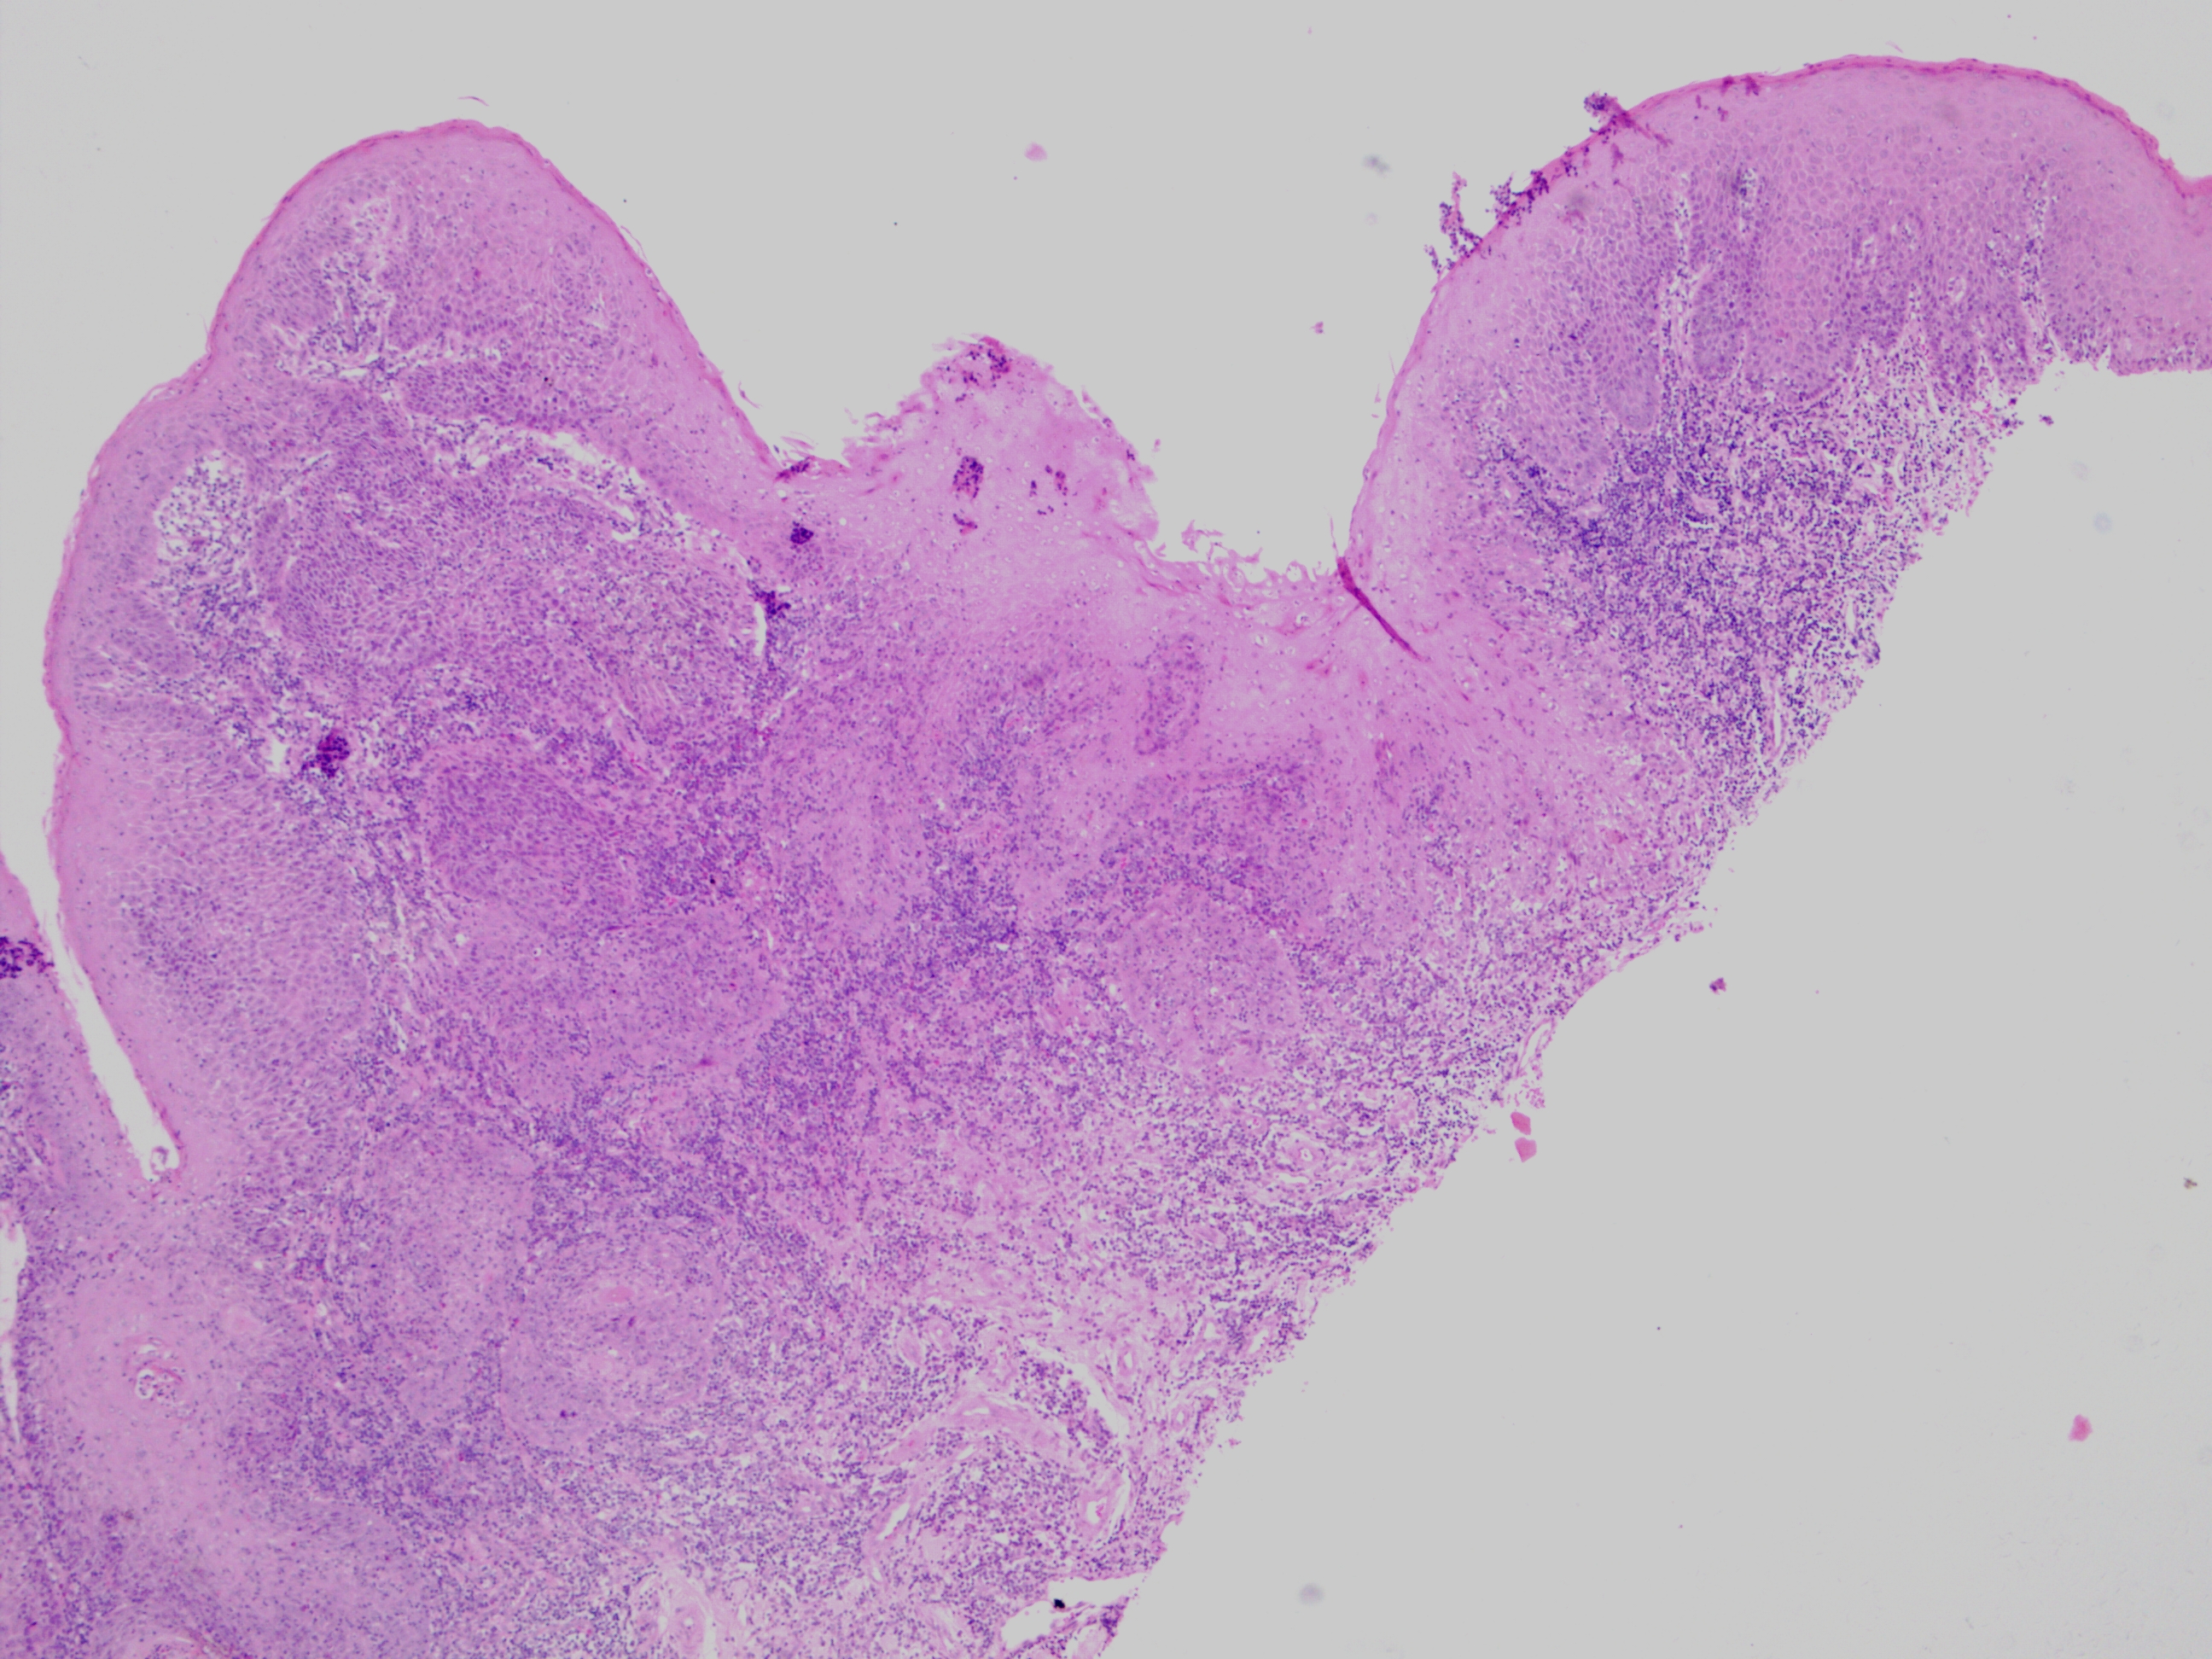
Figure 1. H&E, ×40.
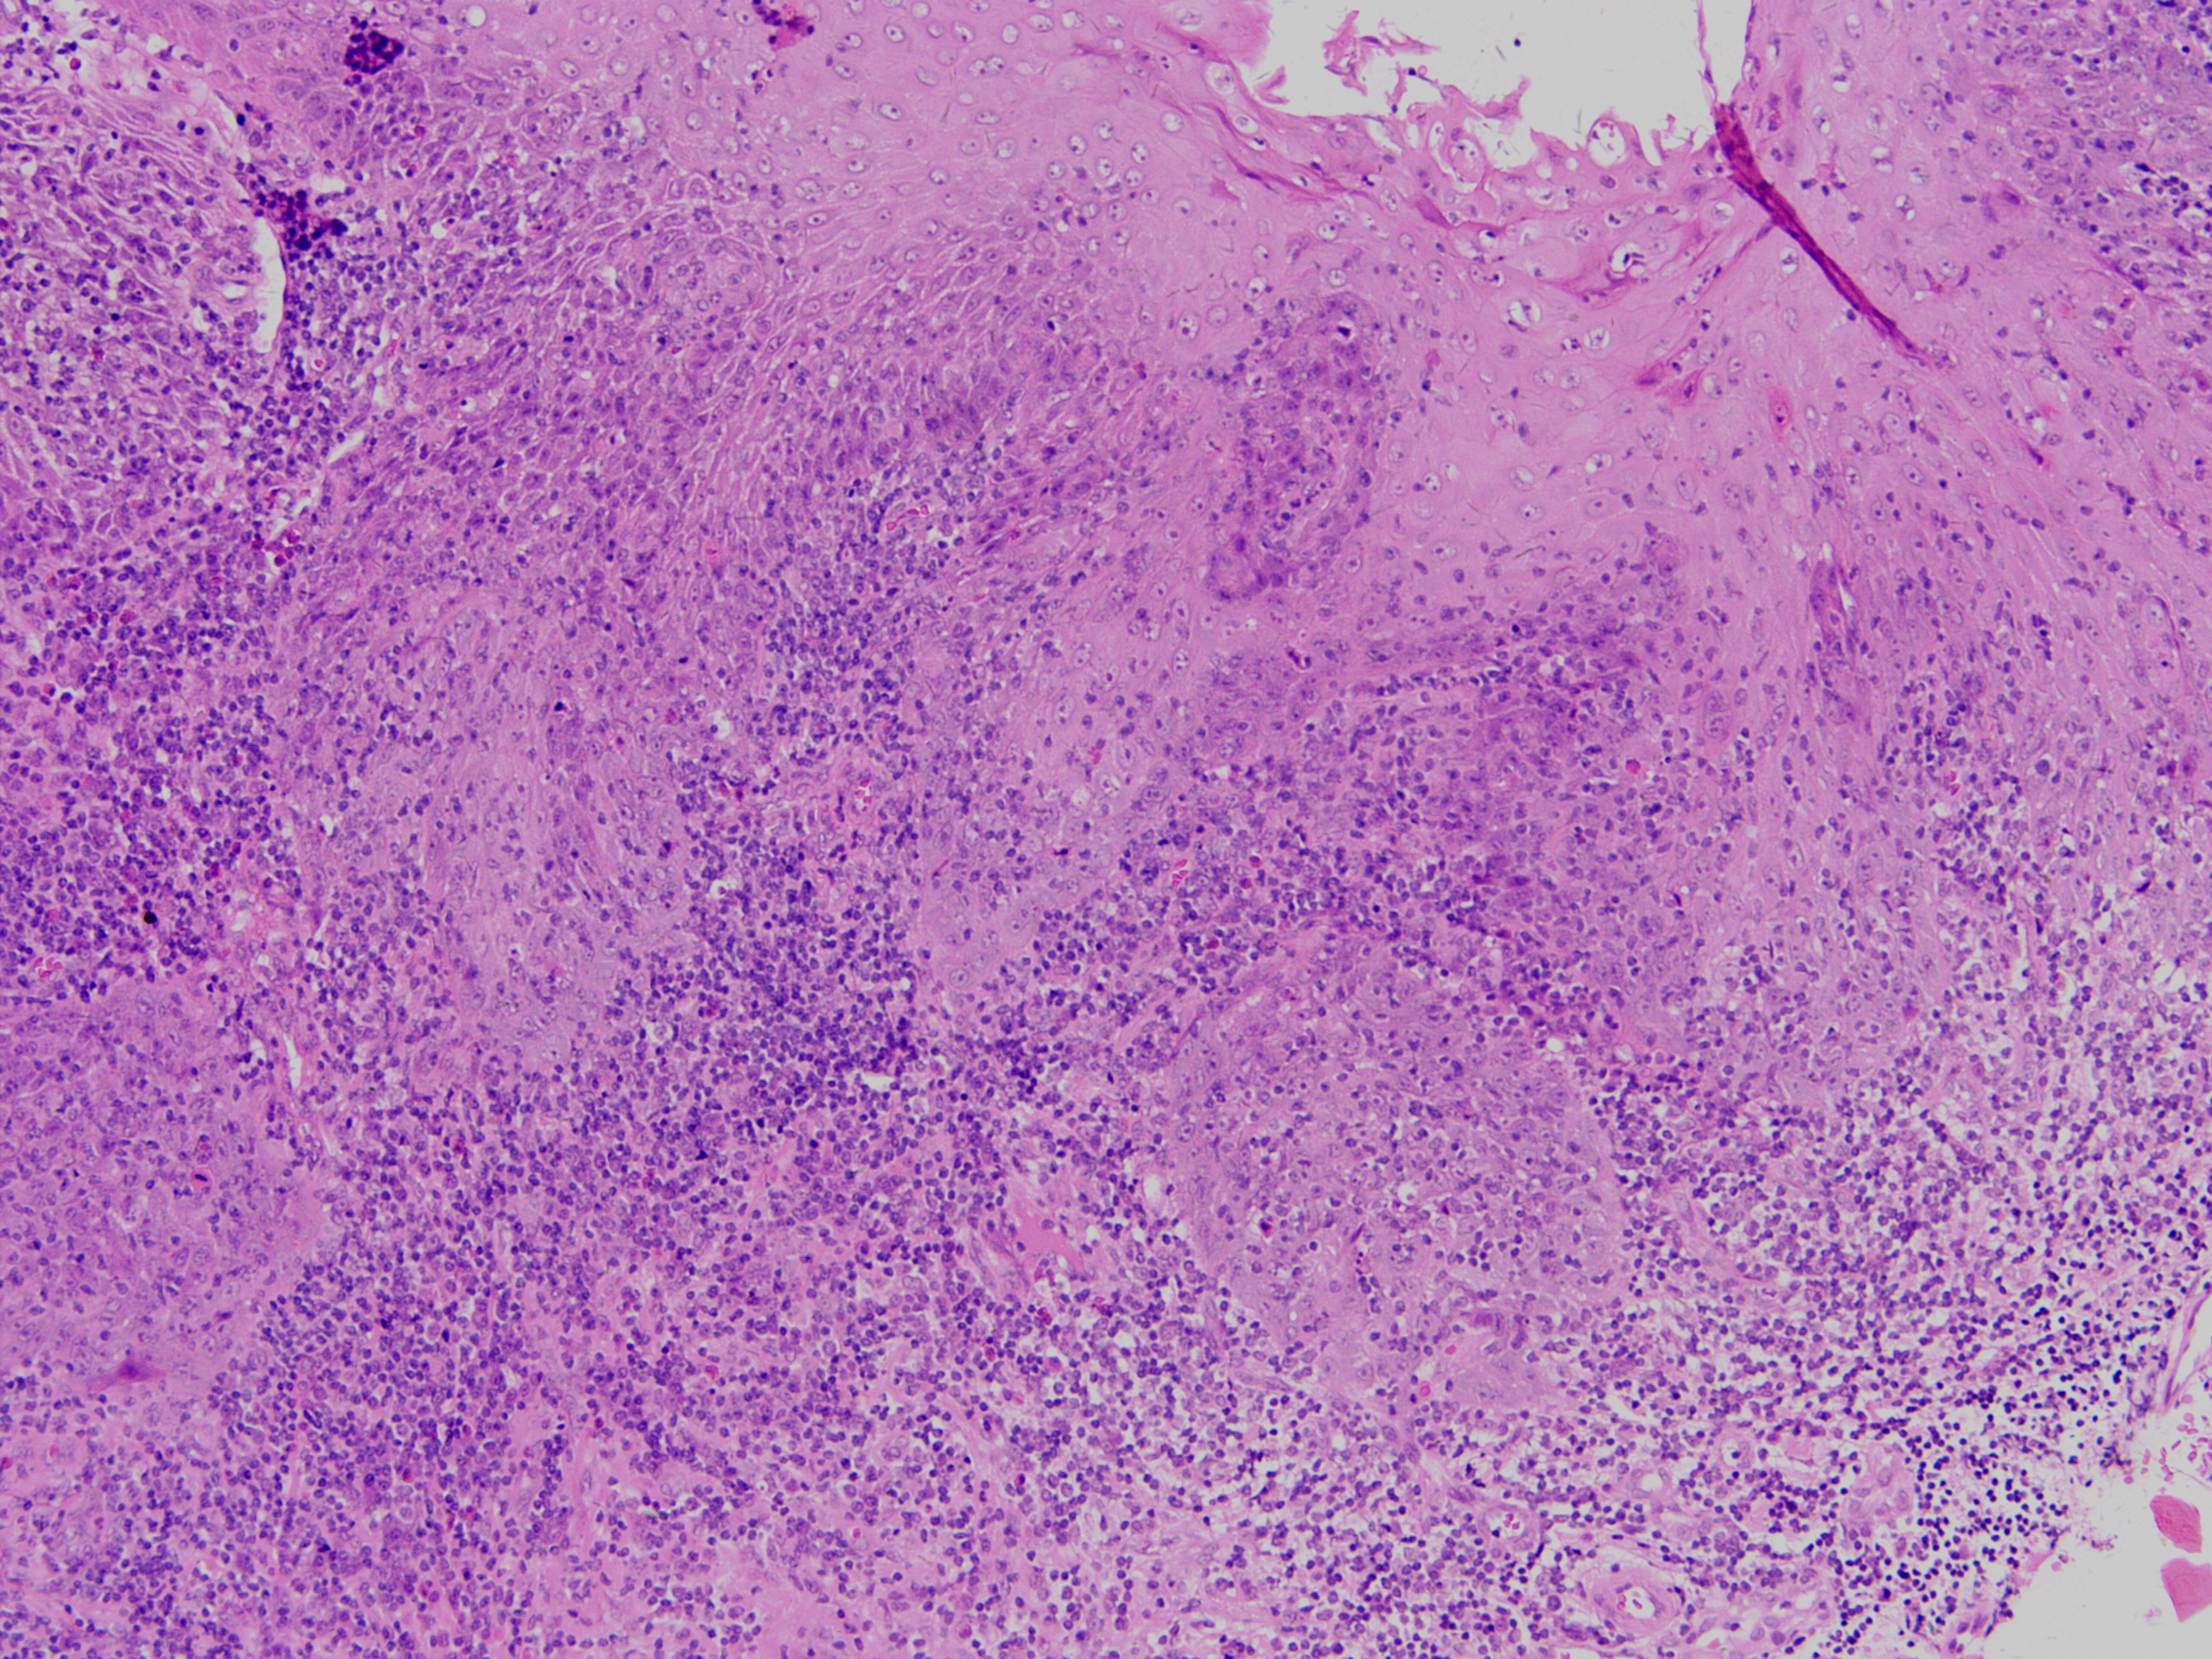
Figure 2. H&E, ×100.
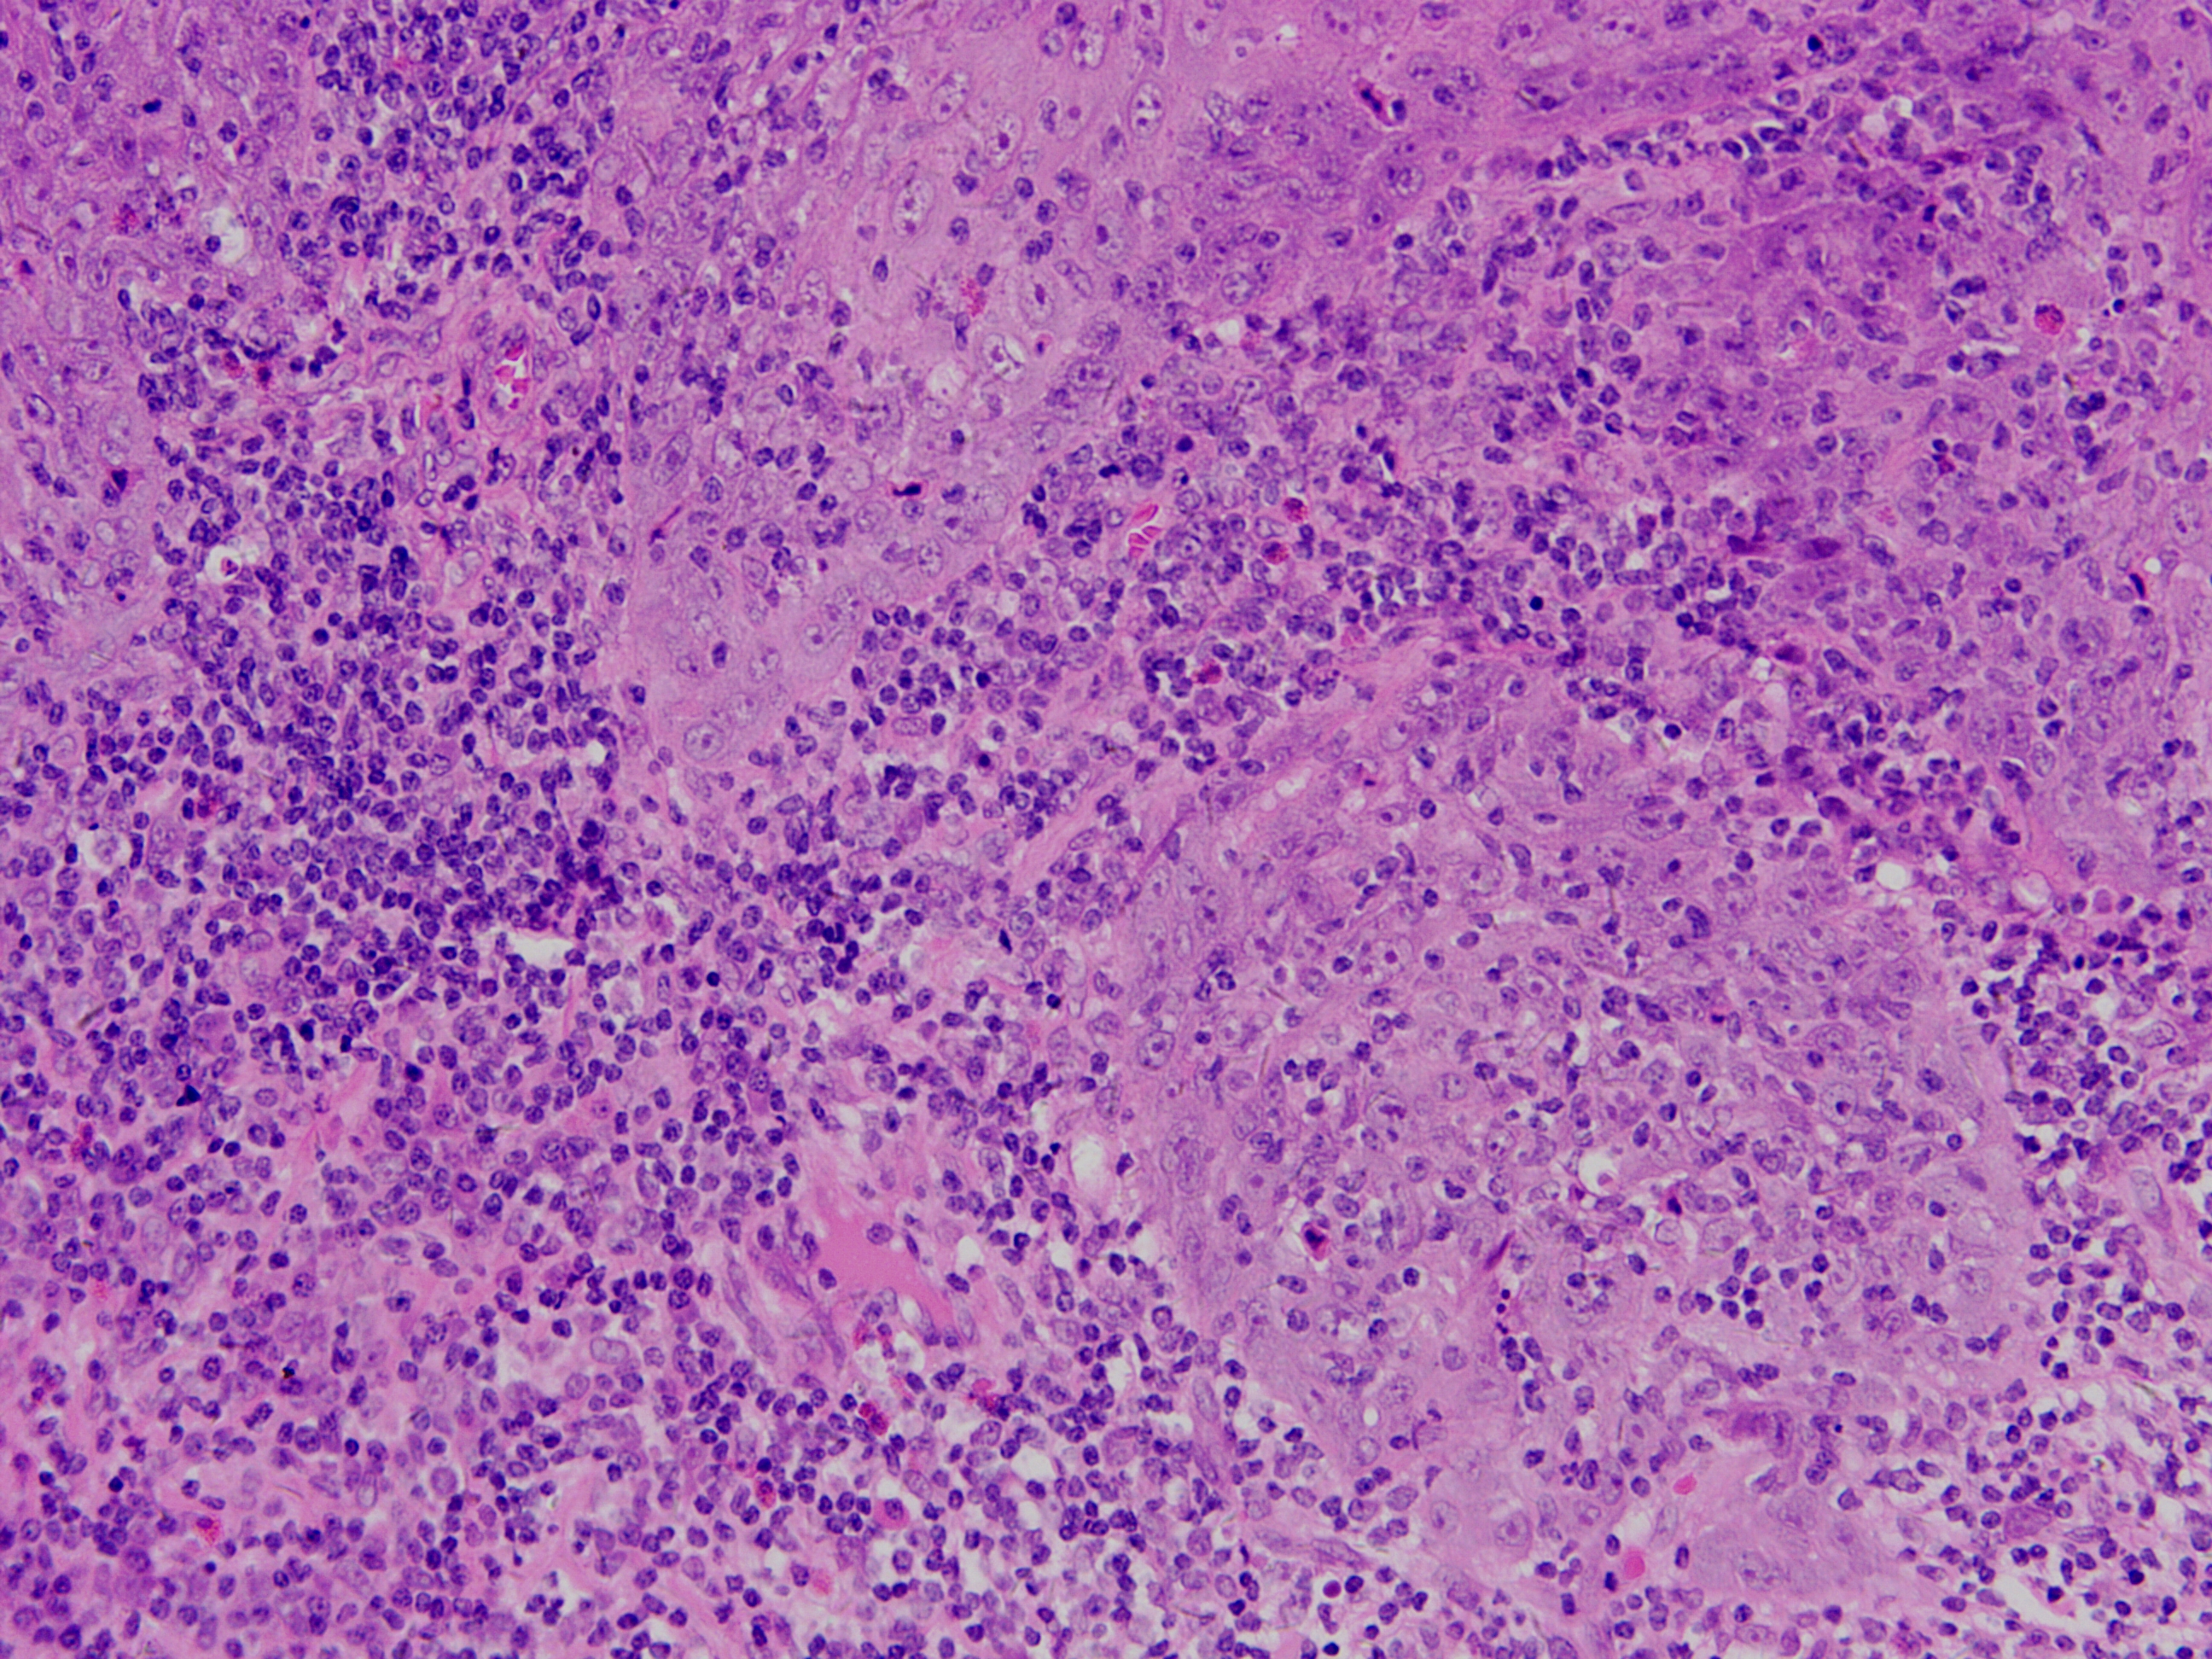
Figure 3. H&E, ×200.
Paraffin section from the tongue, H&E: three microscope photos from the lesion.
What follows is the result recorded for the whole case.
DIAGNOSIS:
Oral squamous cell carcinoma, moderately differentiated.